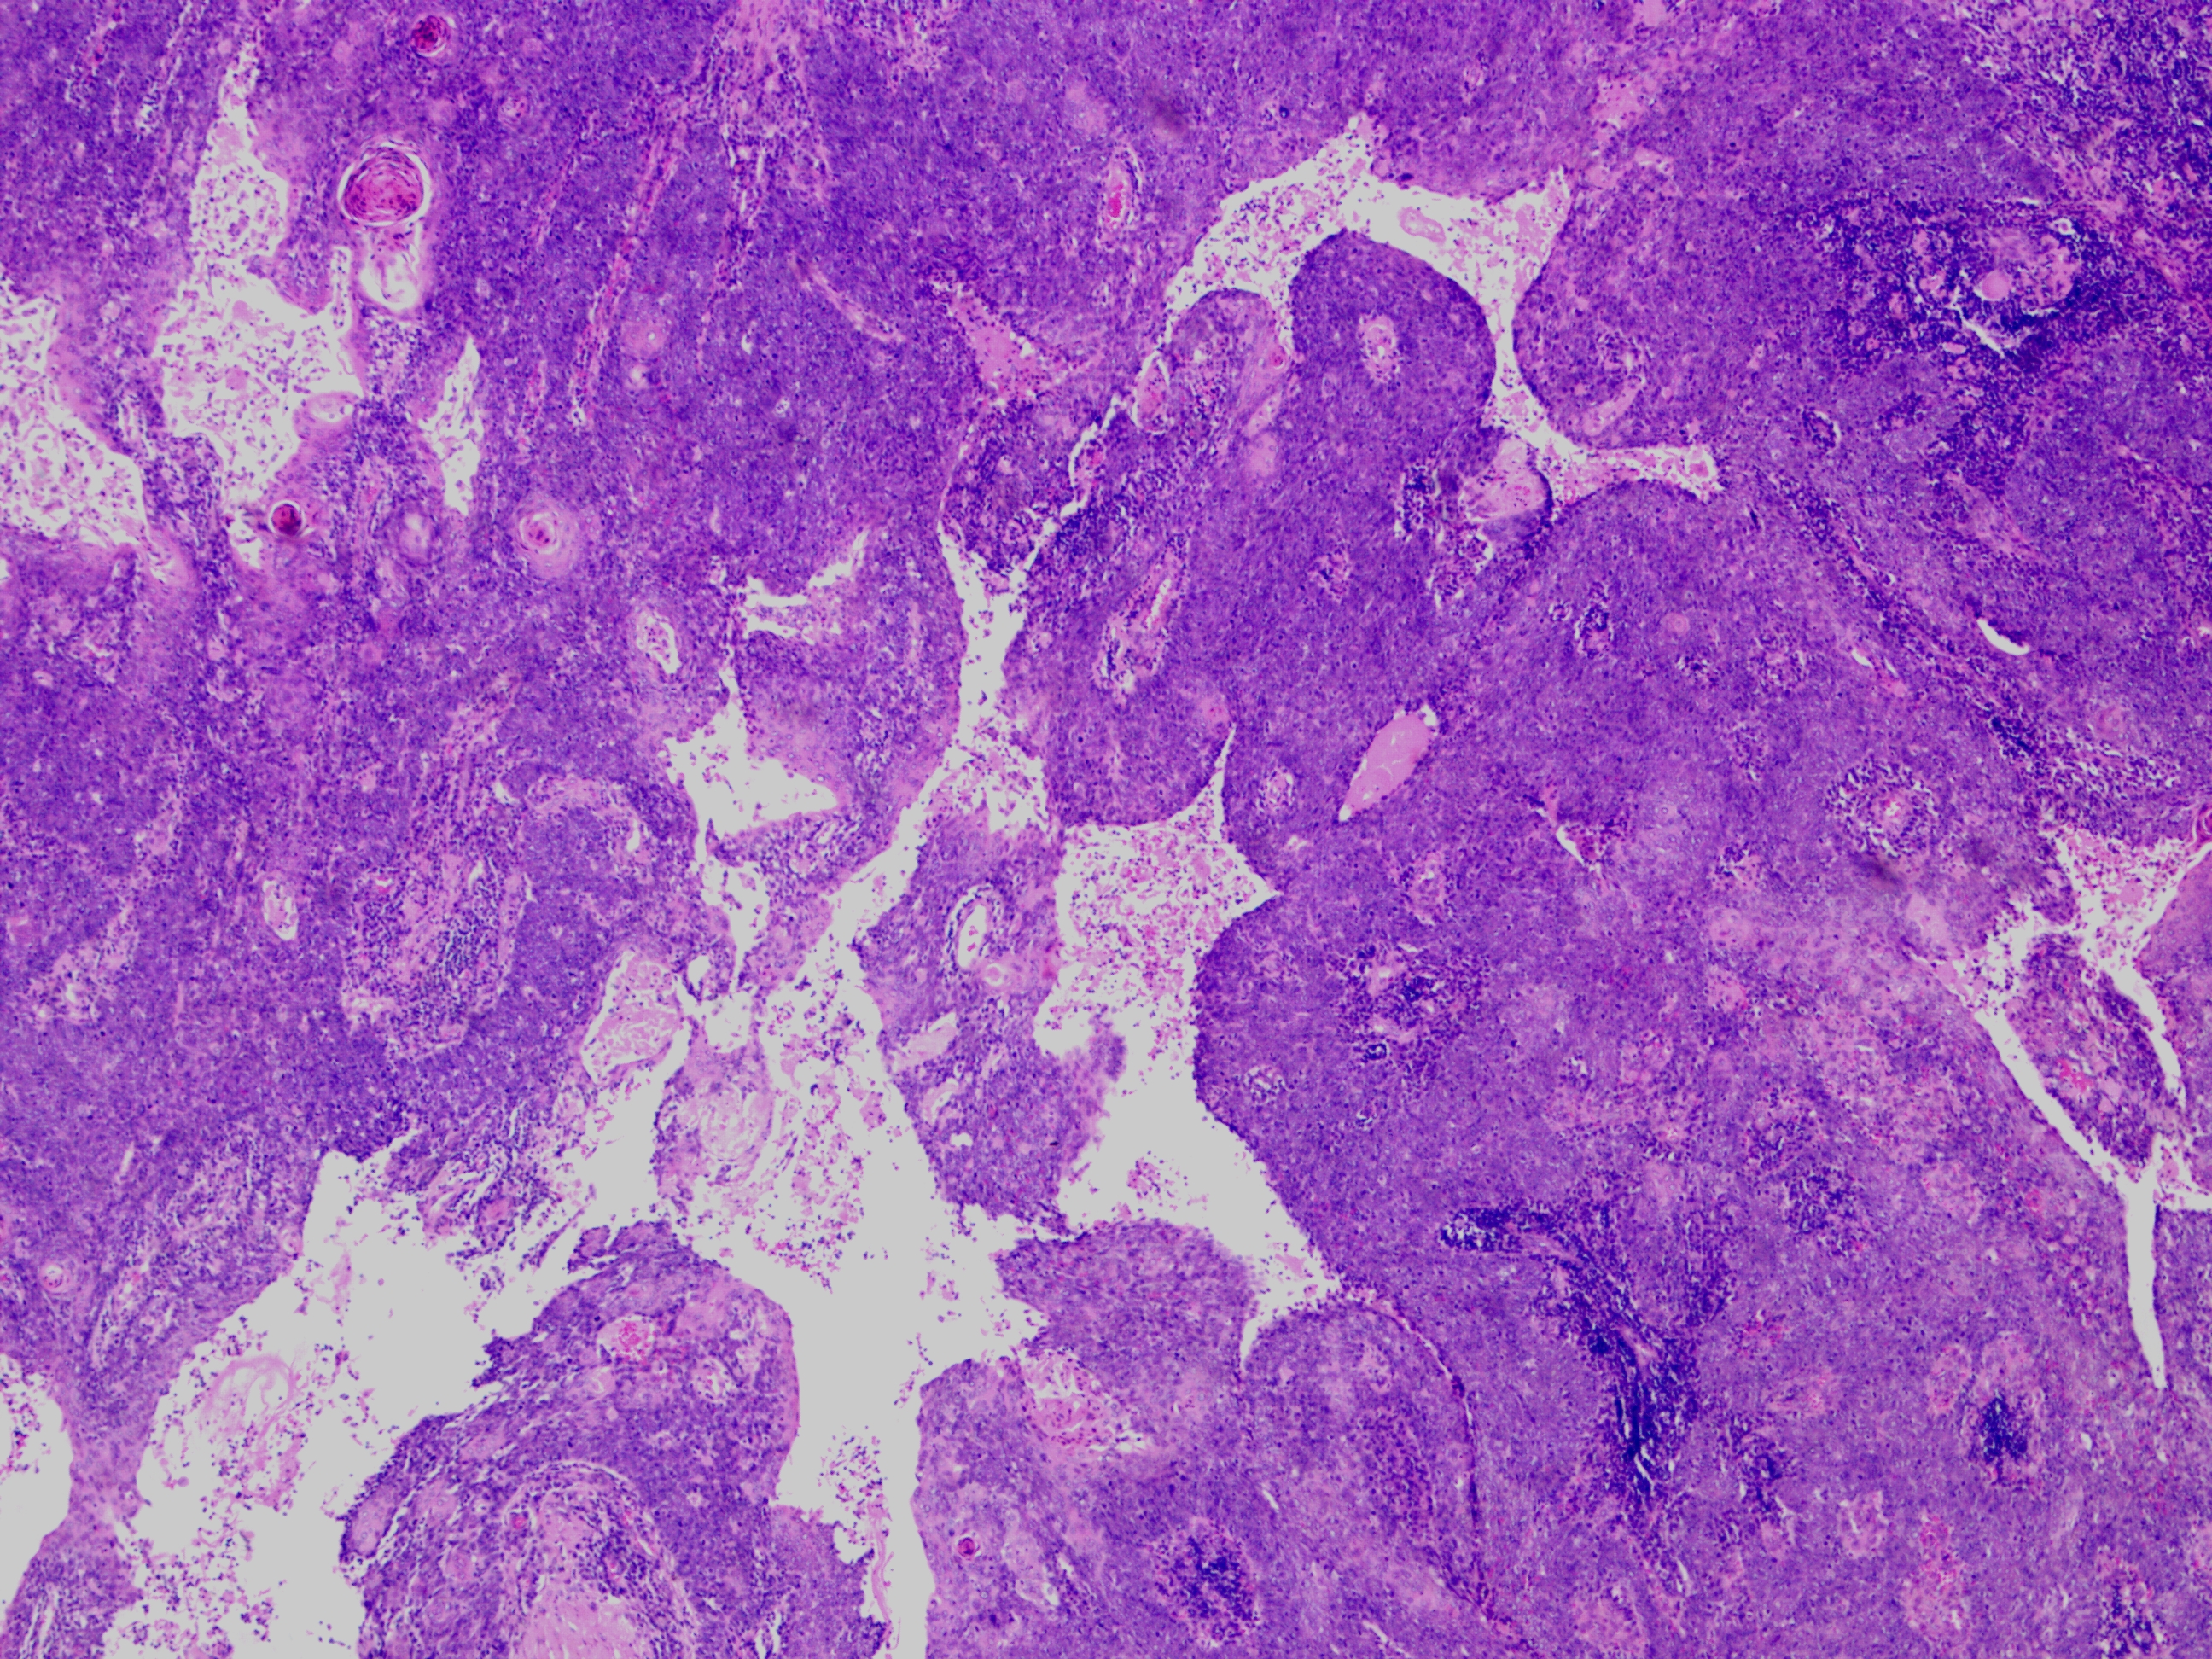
(H&E, ×40)
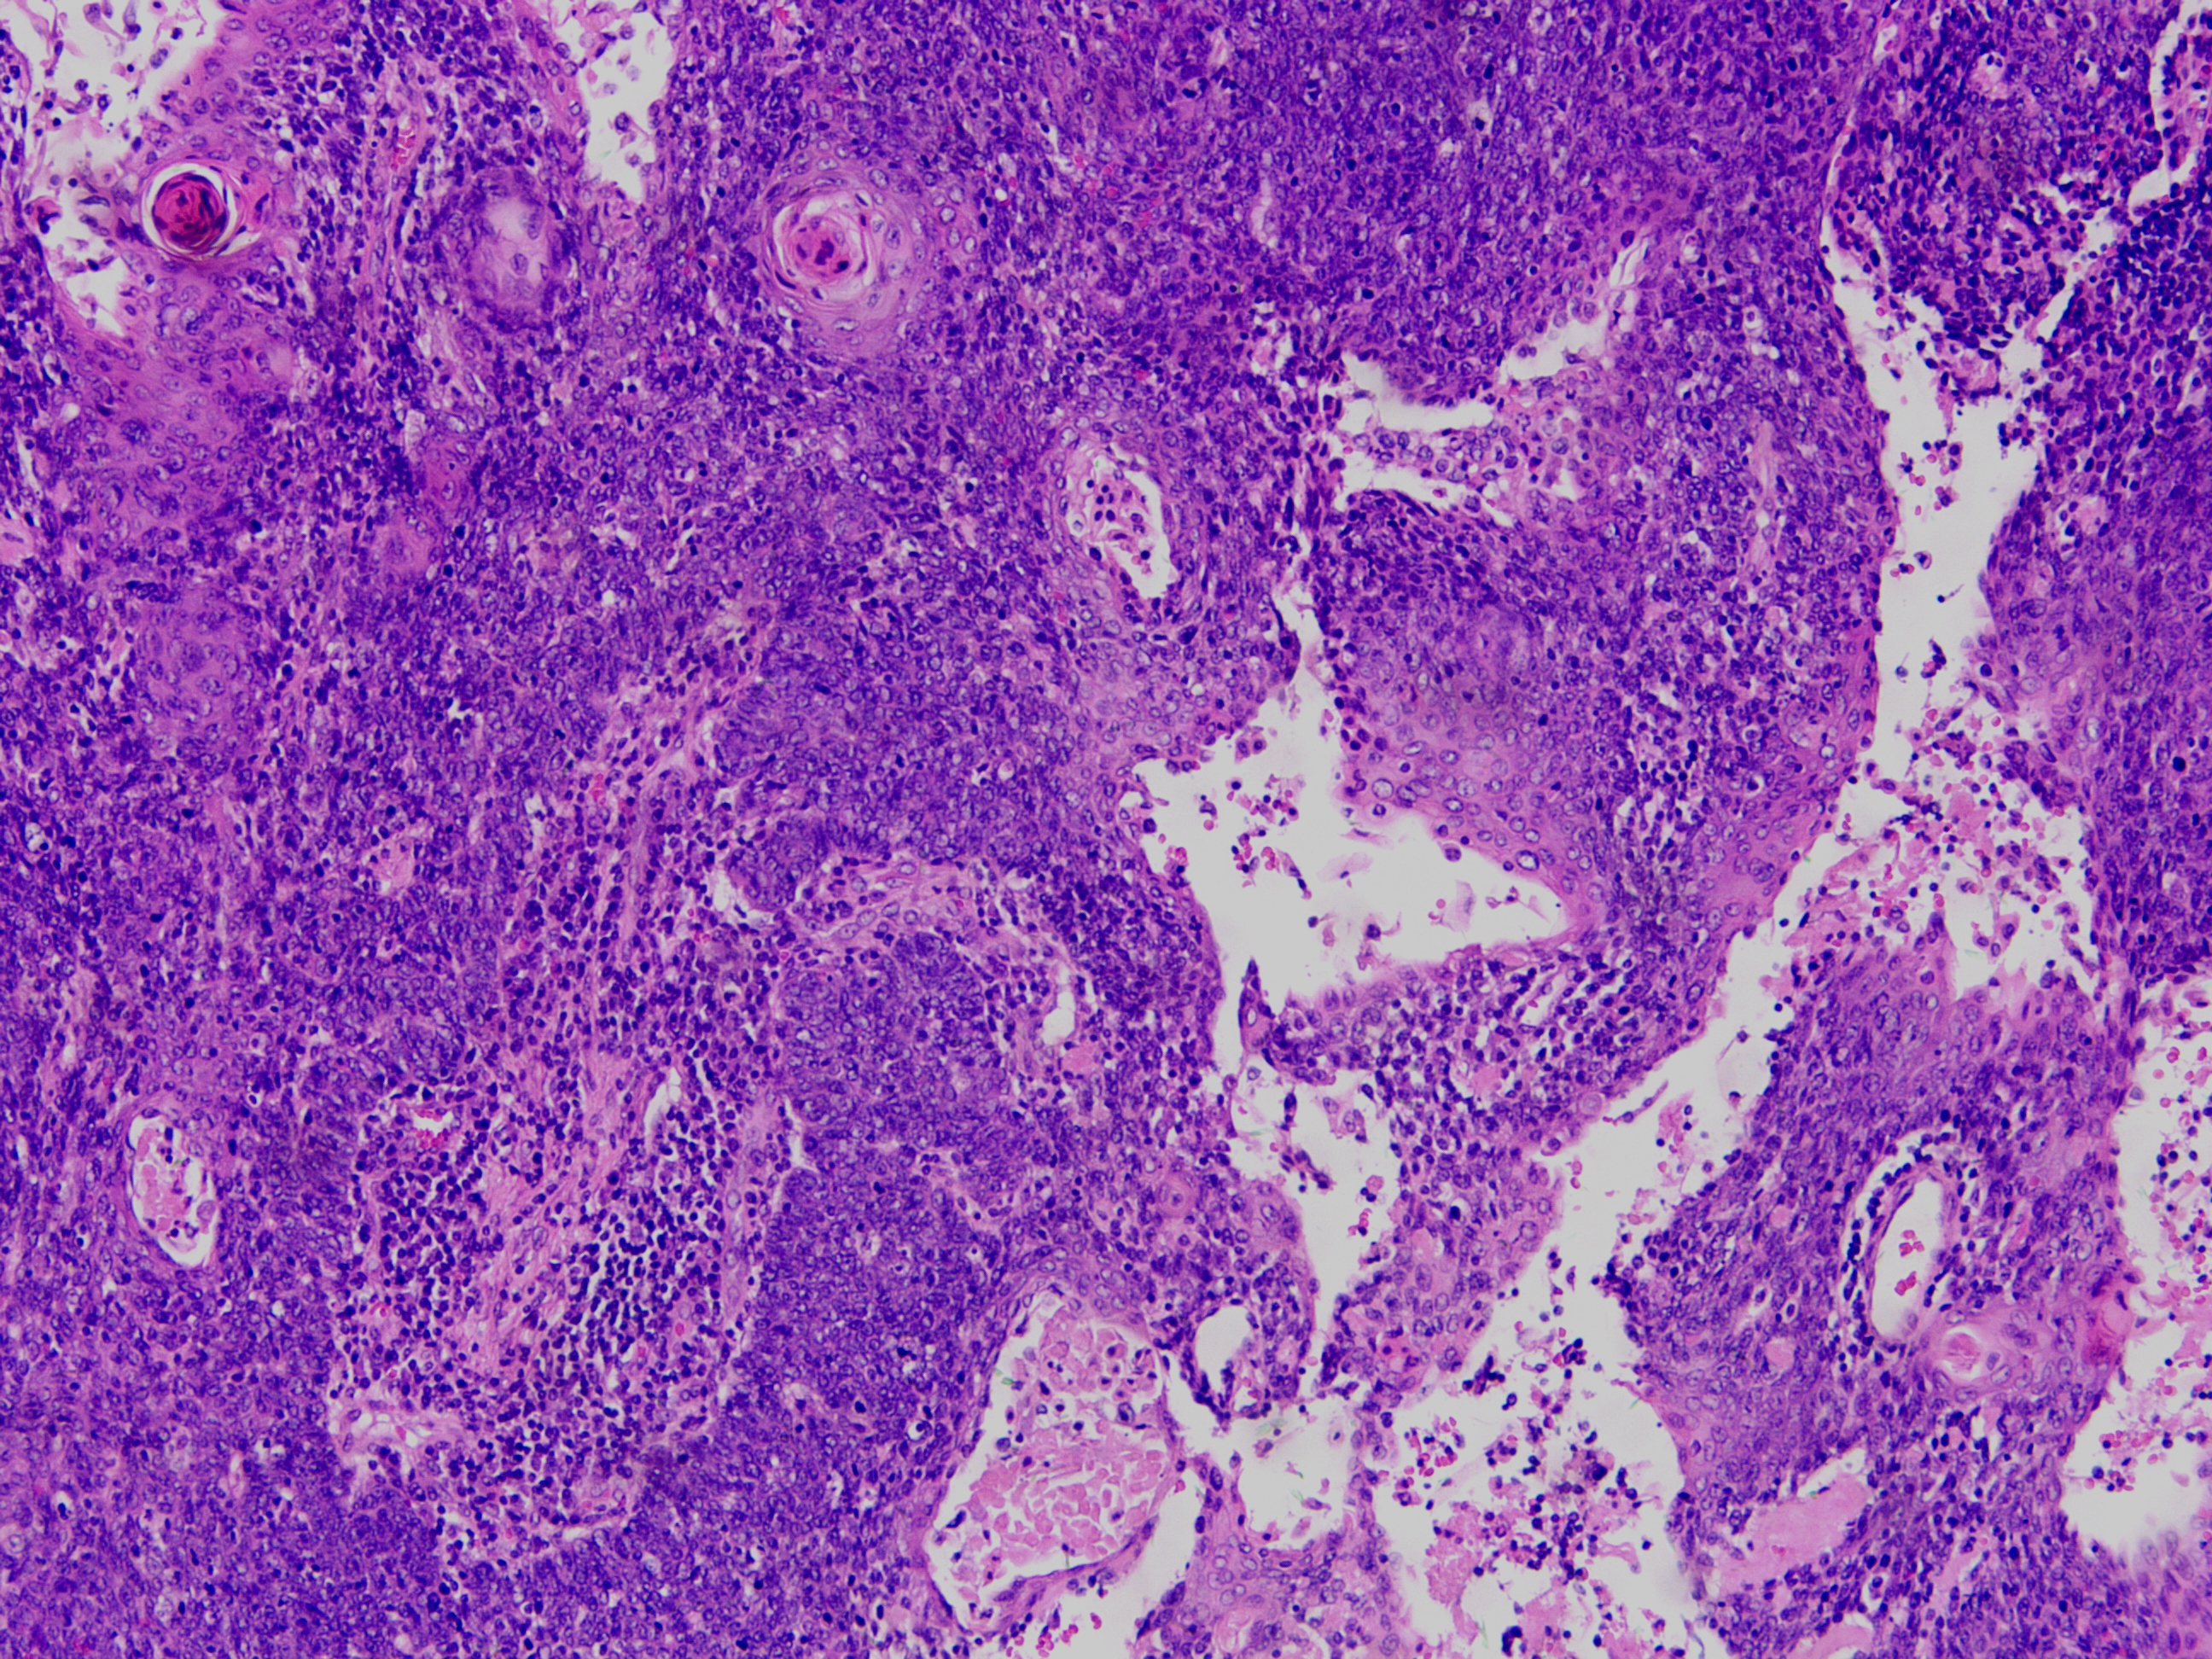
(H&E, ×100)
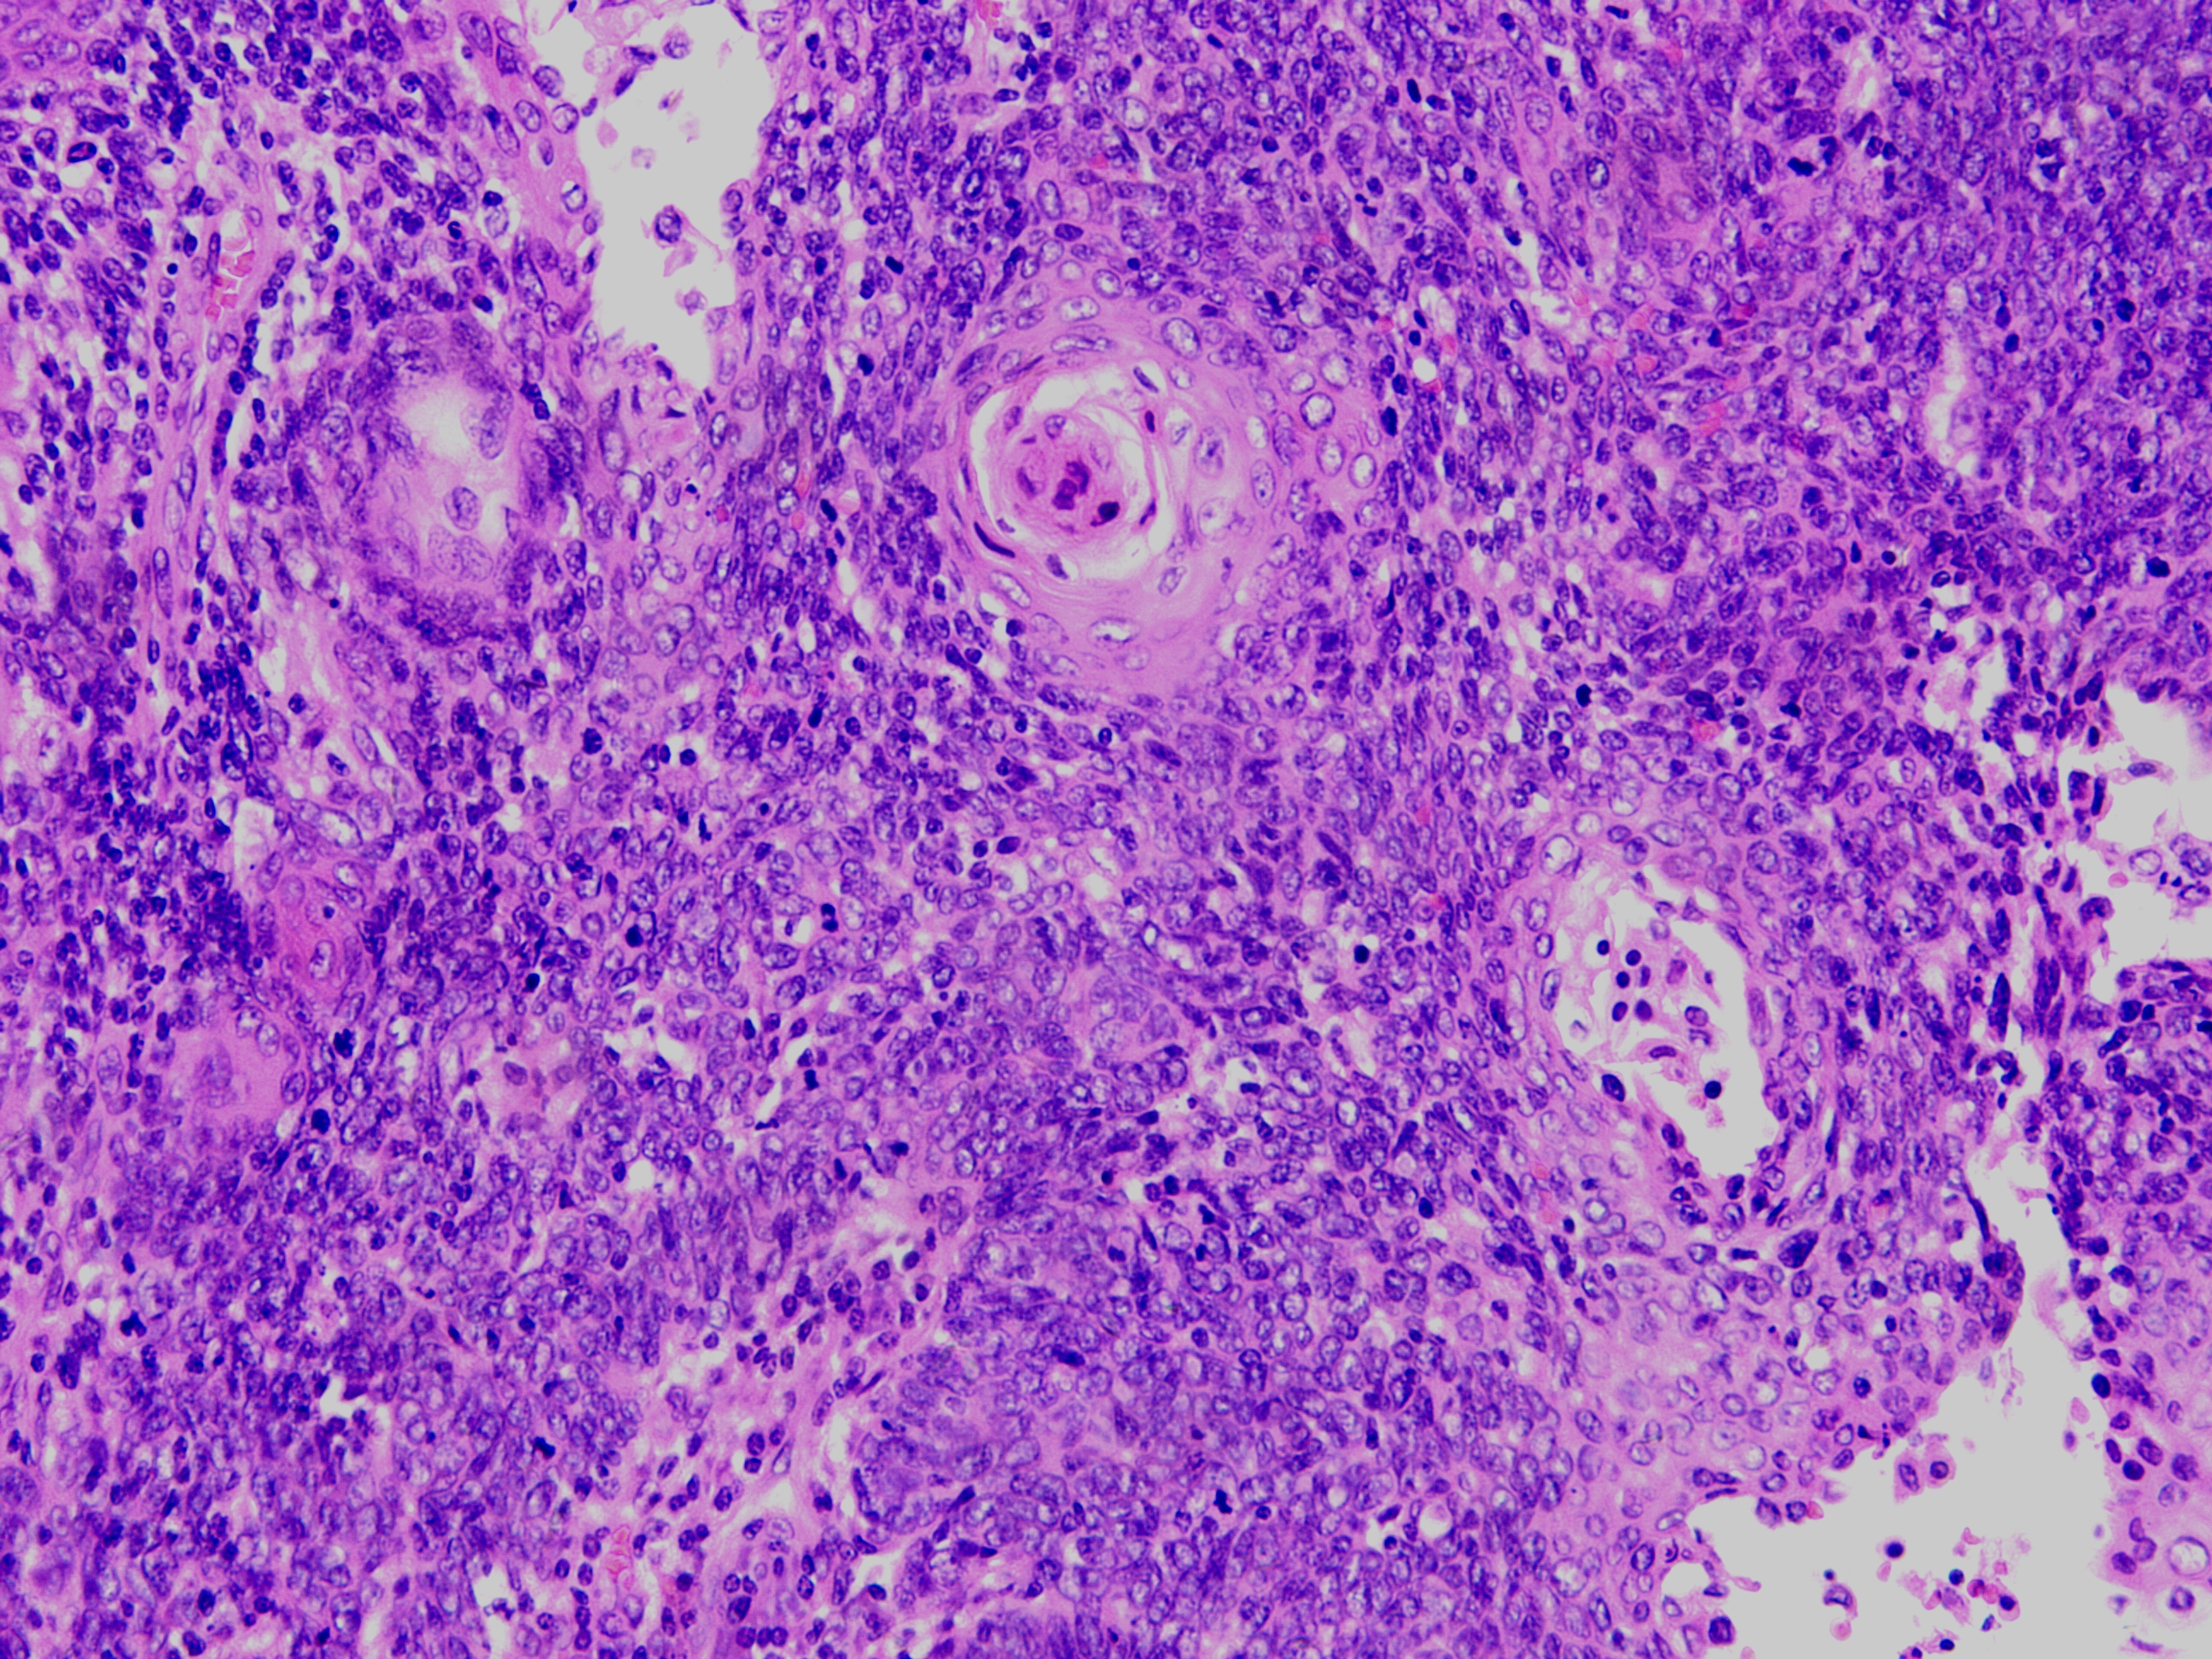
(H&E, ×200)
H&E-stained tissue from a patient who had surgery for a lesion of the oropharynx or palate. The photos show the center of the lesion.
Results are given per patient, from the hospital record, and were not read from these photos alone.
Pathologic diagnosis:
Poorly differentiated squamous cell carcinoma of the oropharynx or palate.
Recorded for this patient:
No evidence of perineural invasion, vascular invasion or regional lymph node metastasis is recorded. The record gives the resection margin as negative.